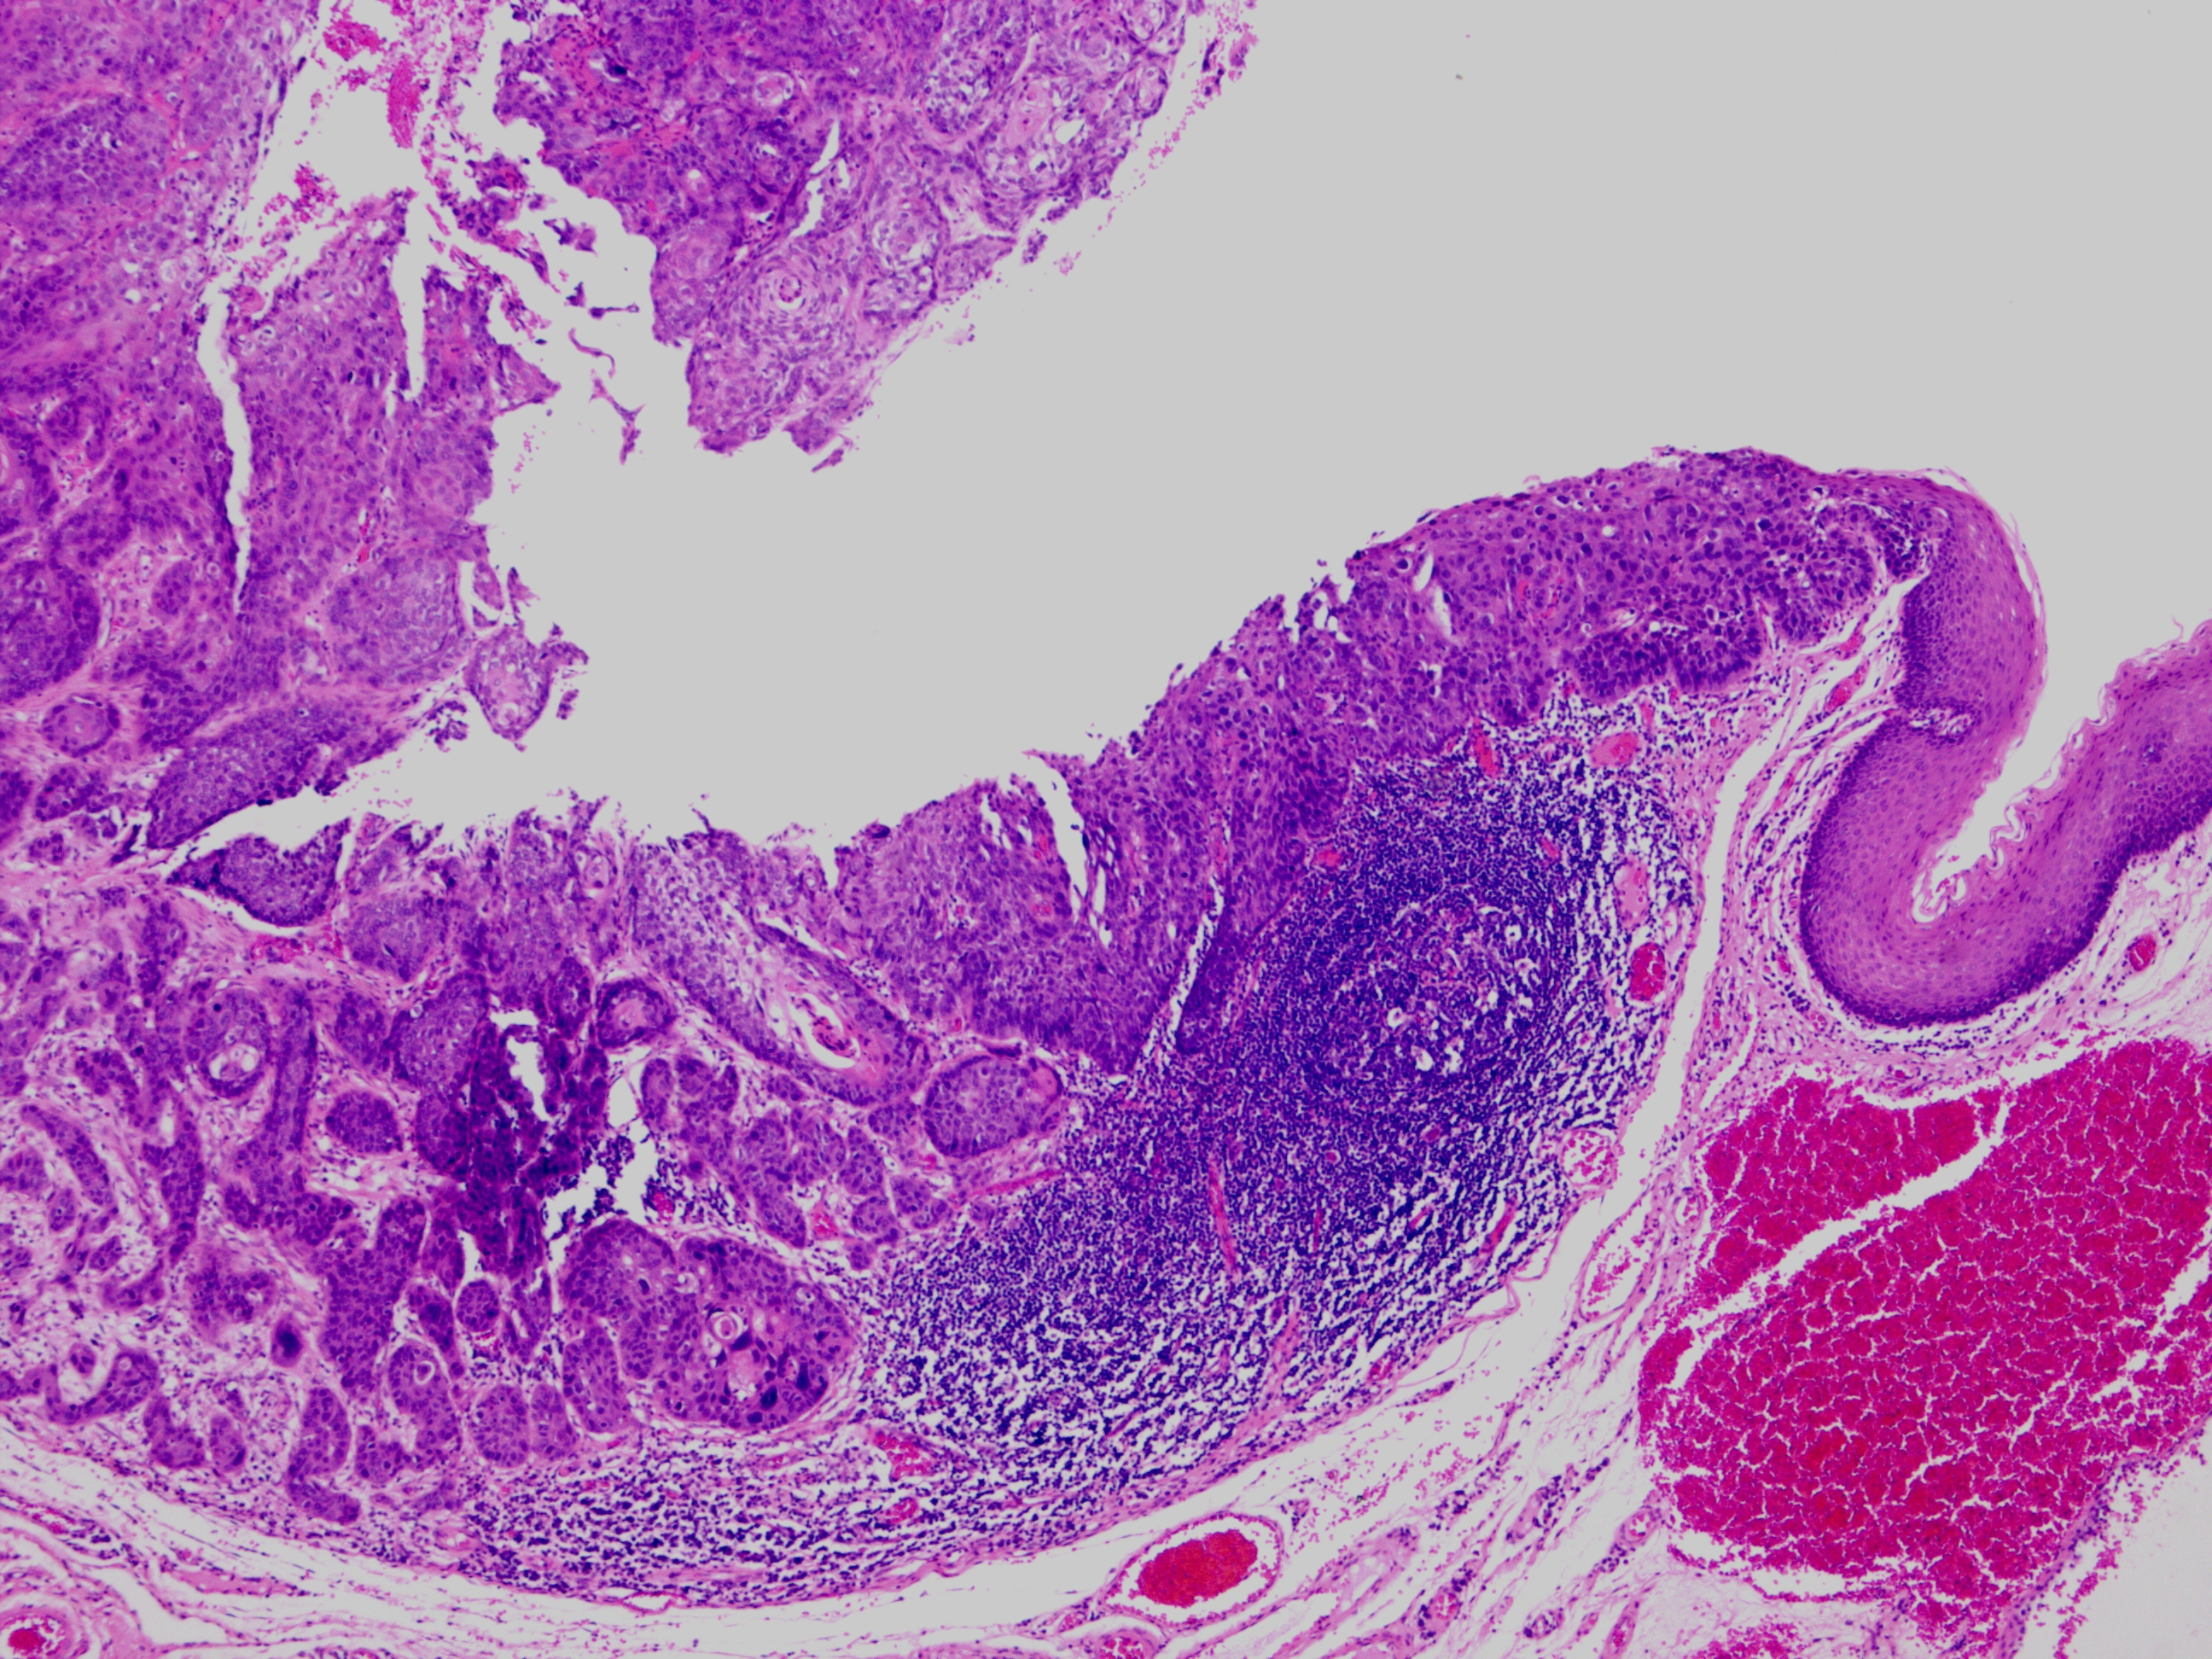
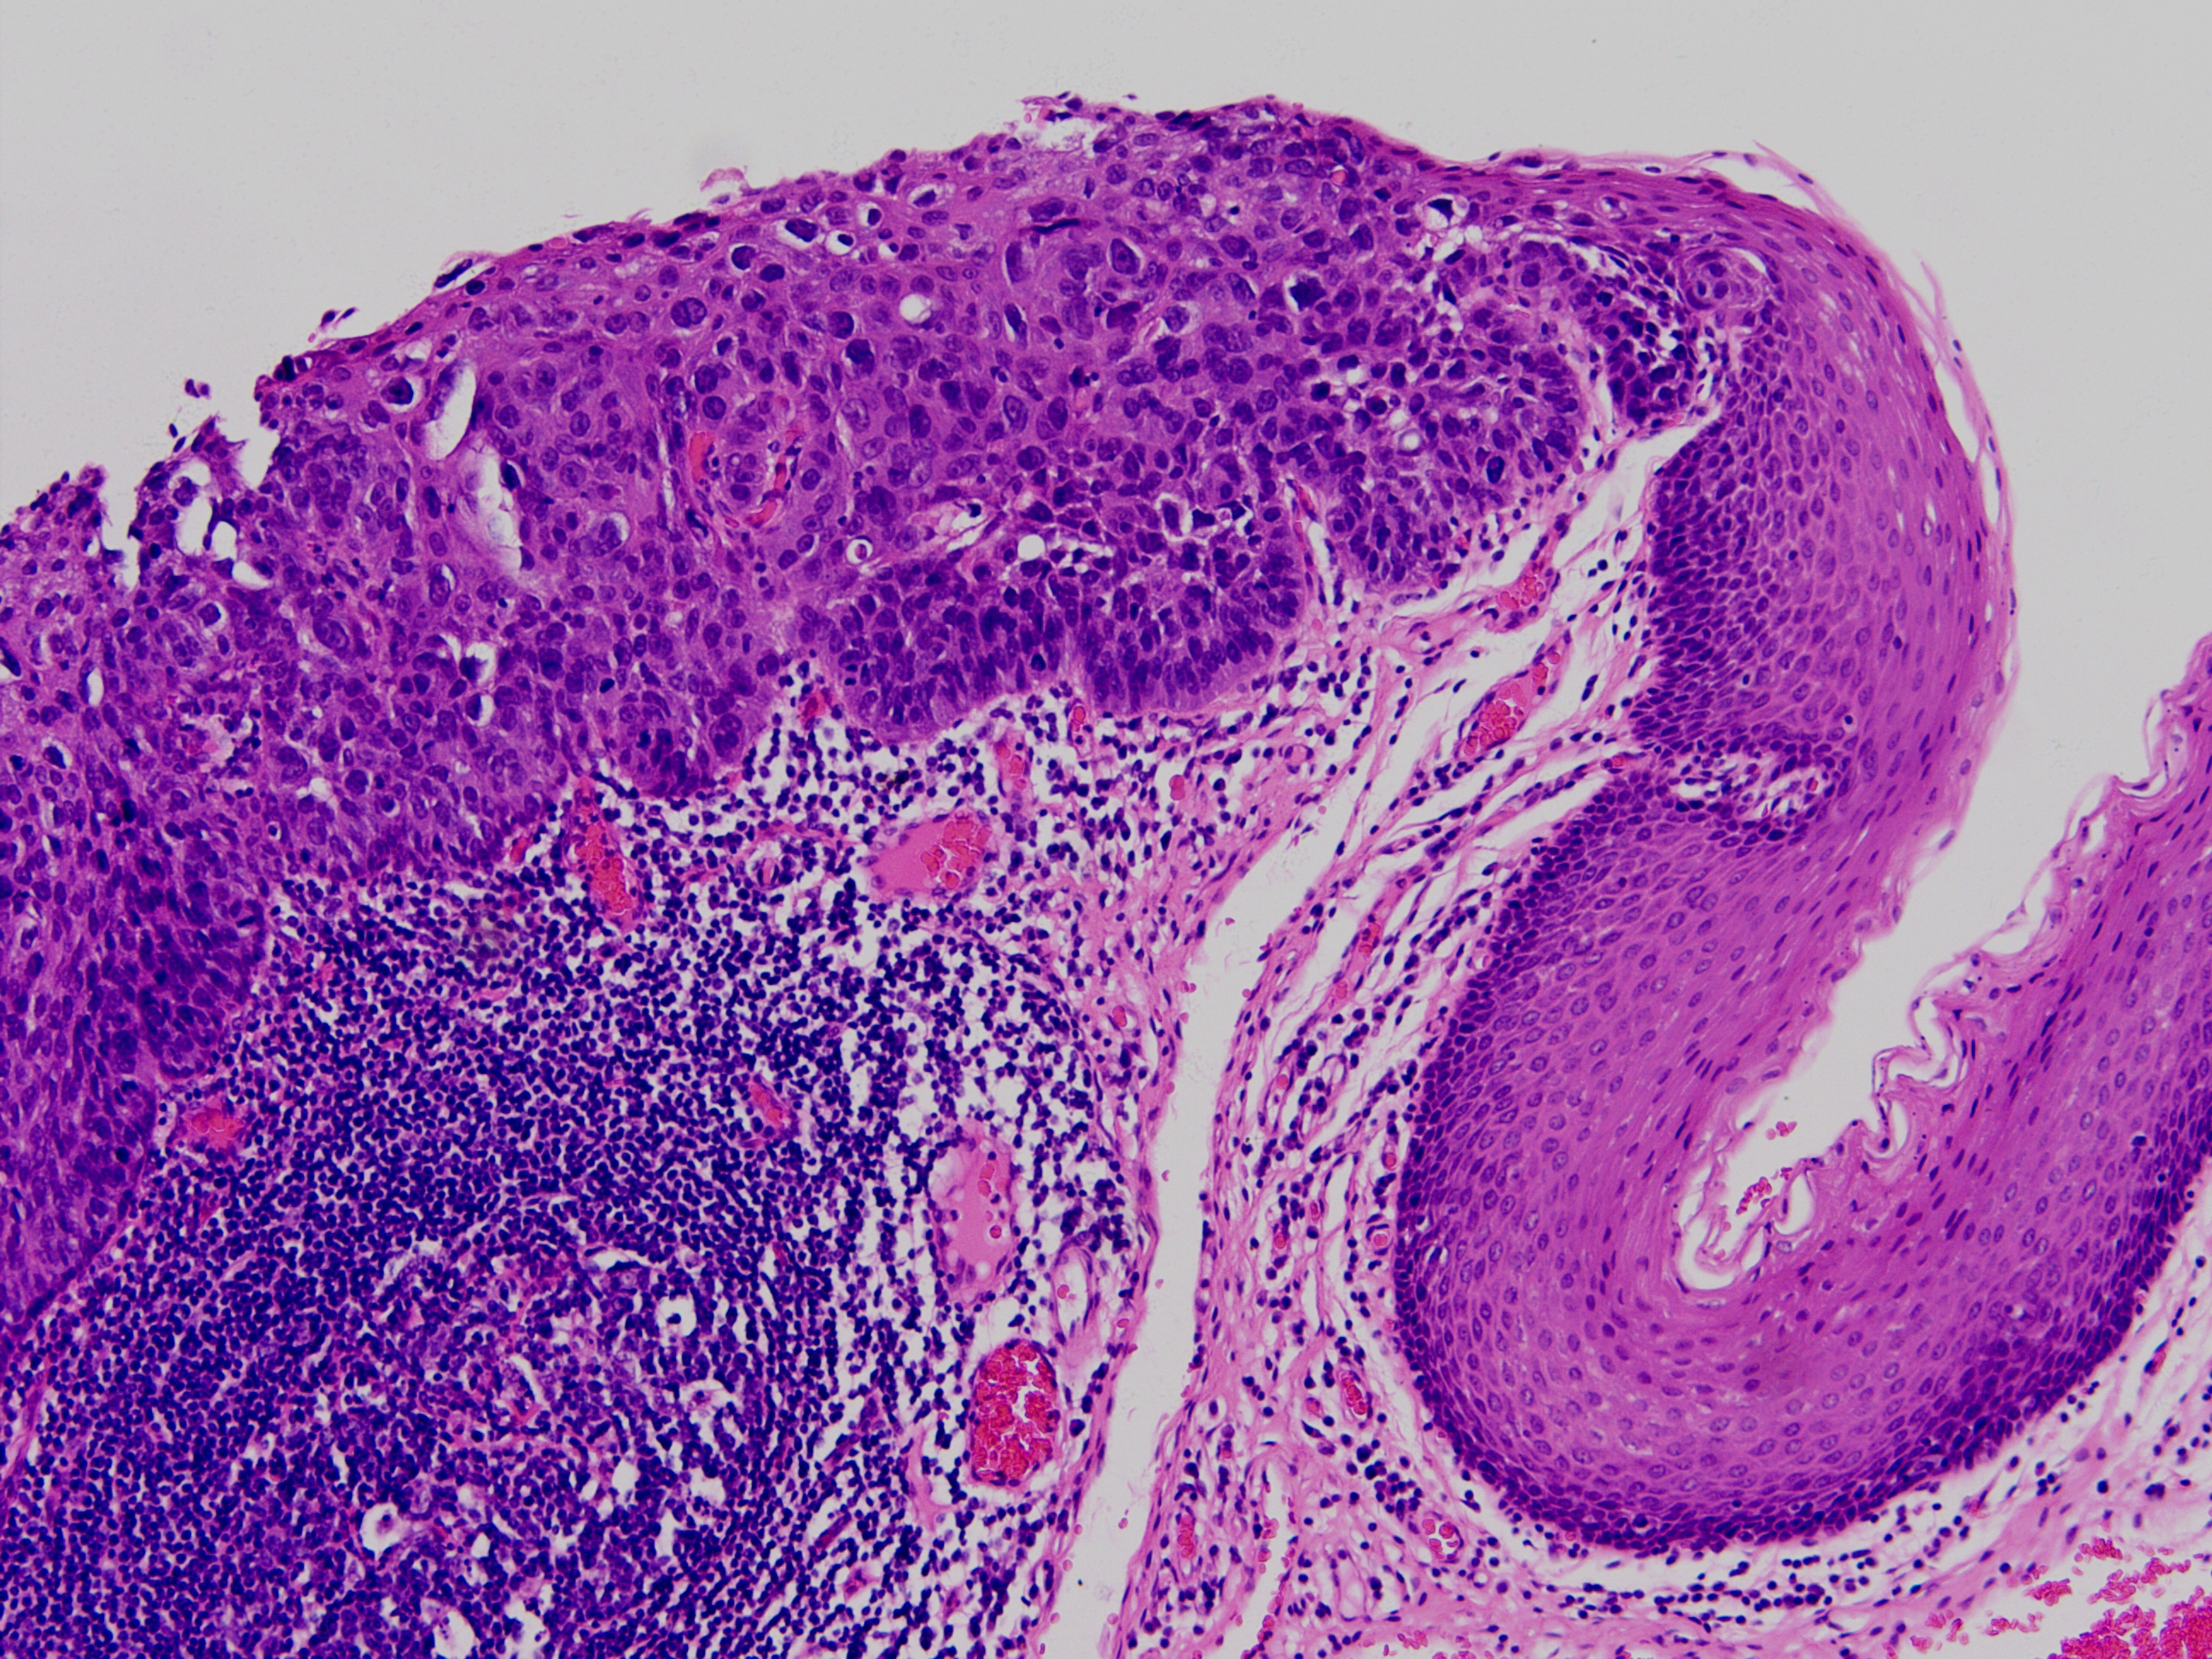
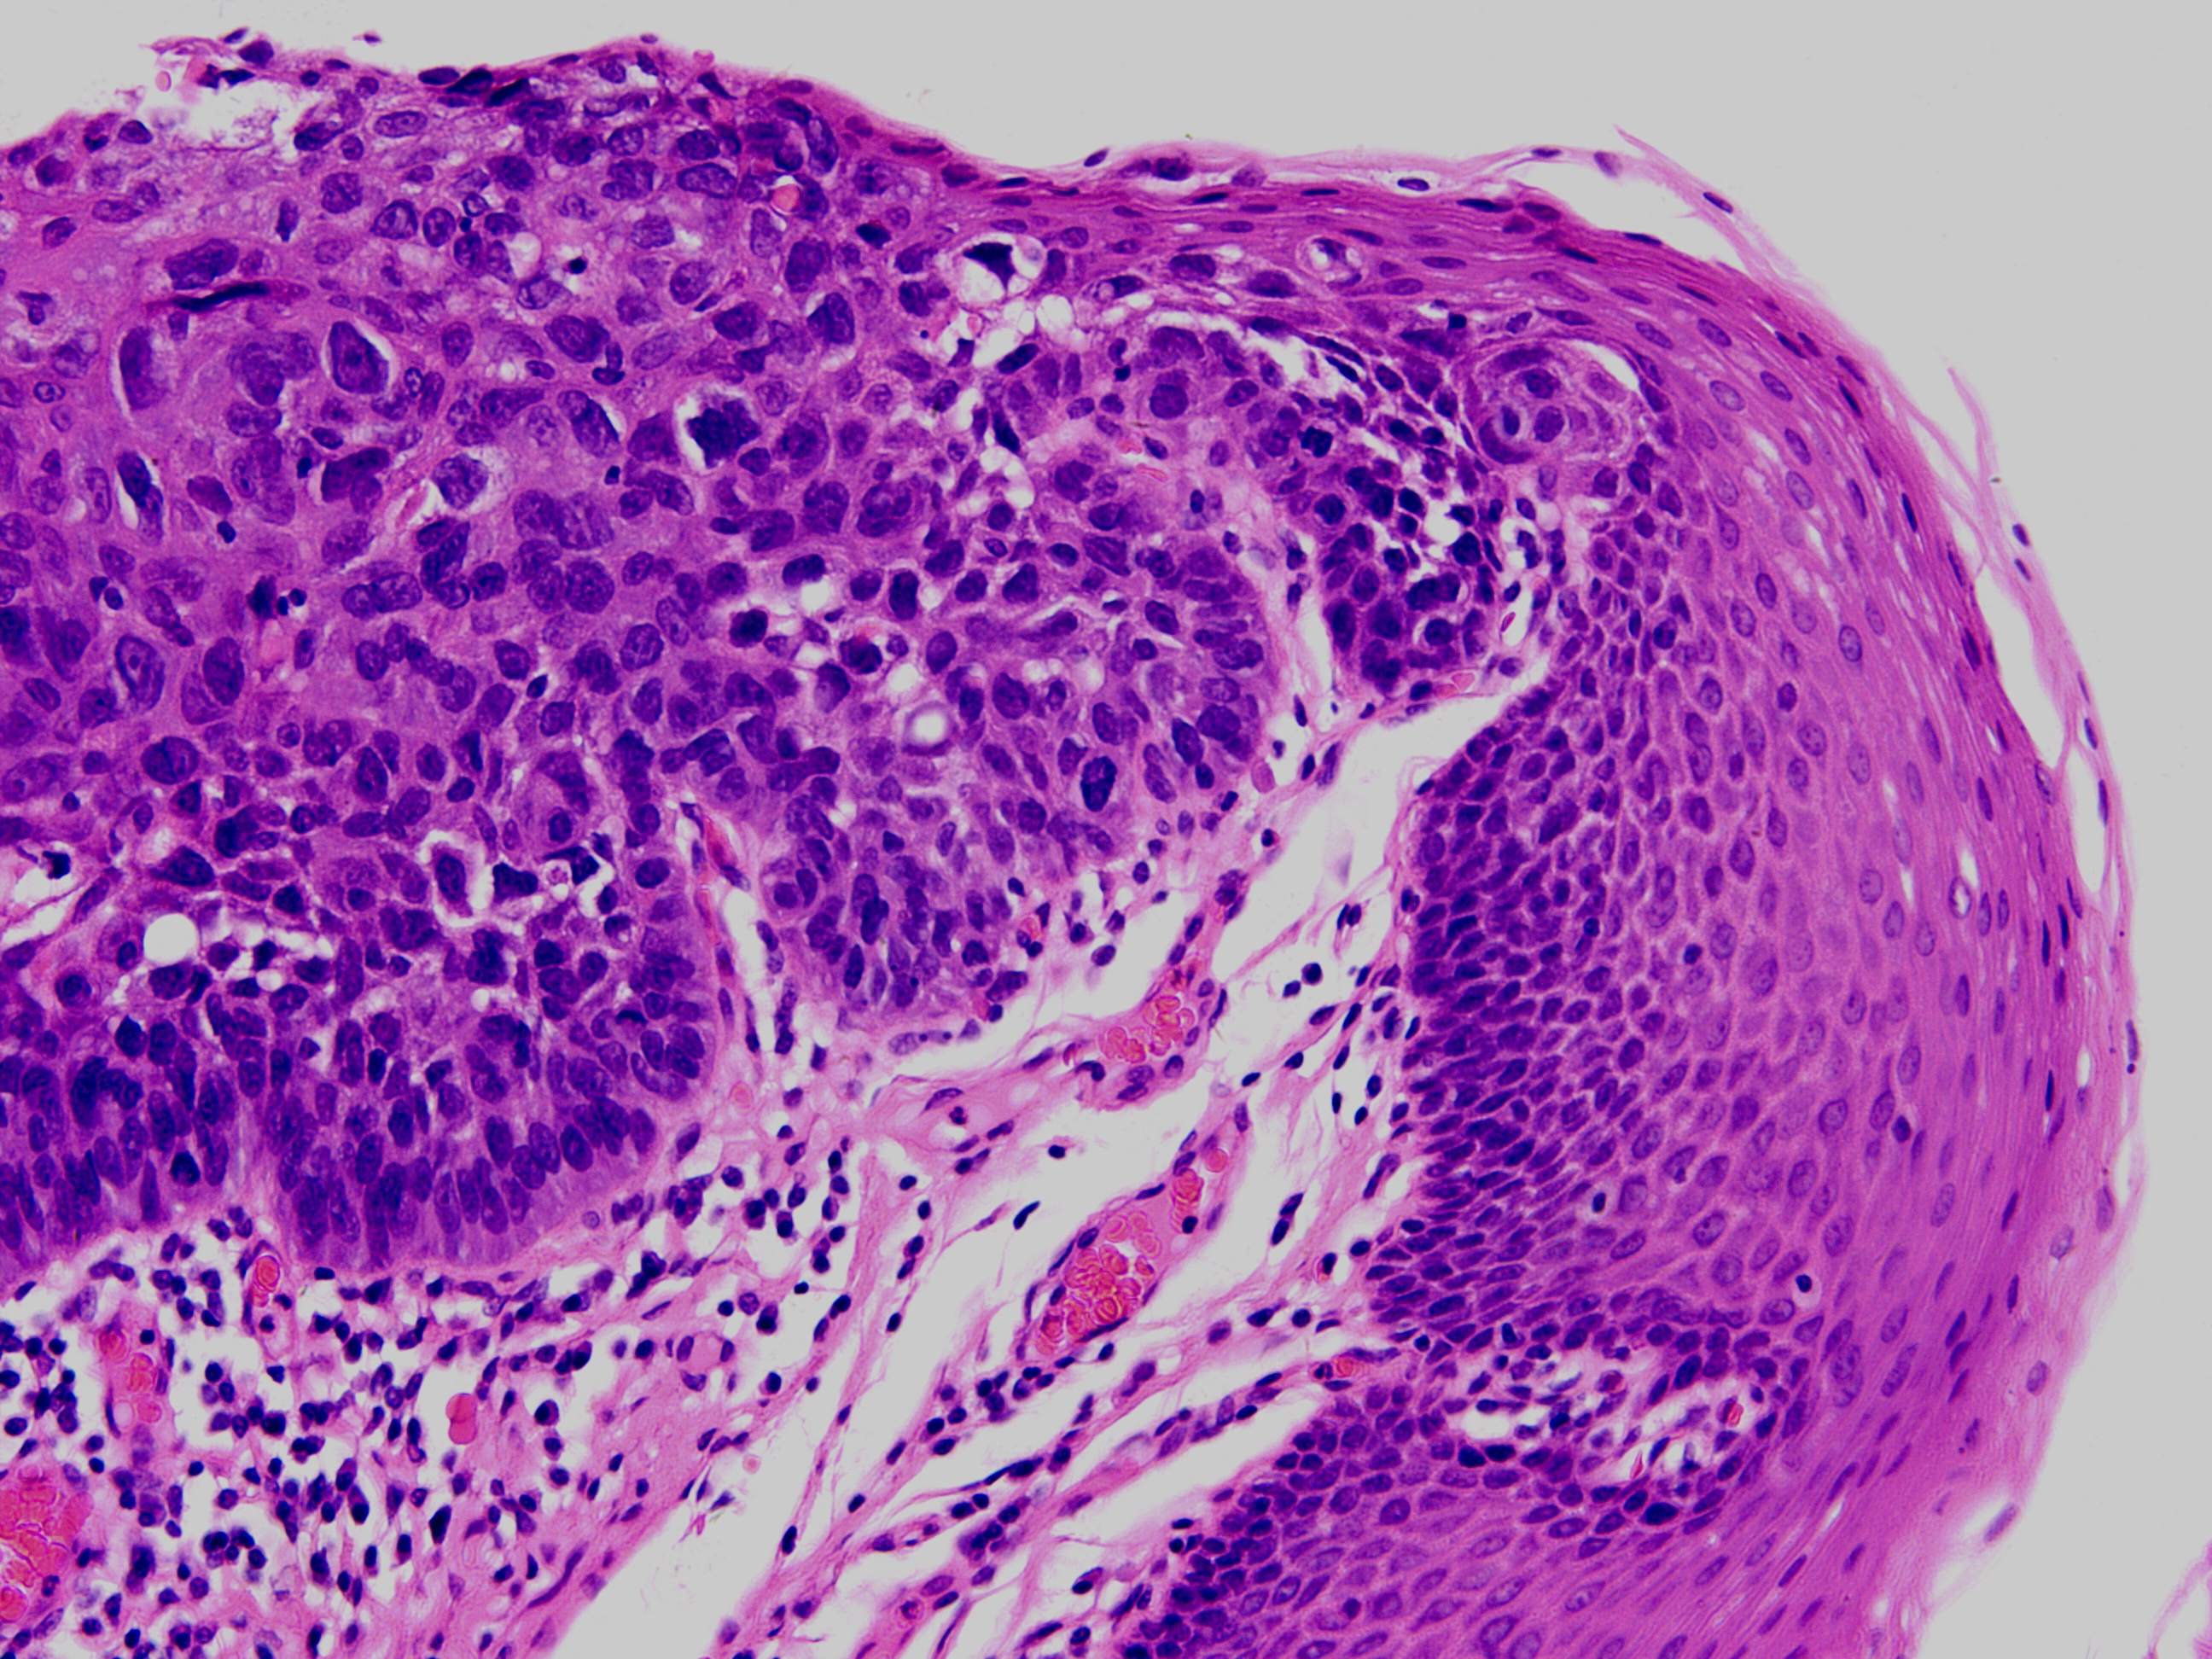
Paraffin section from the oropharynx or palate, H&E: three views of one area from the tumor at original magnifications of x40, x100 and x200, in that order.
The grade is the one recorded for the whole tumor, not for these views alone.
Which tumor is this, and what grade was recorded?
Moderately differentiated squamous cell carcinoma of the oropharynx or palate.